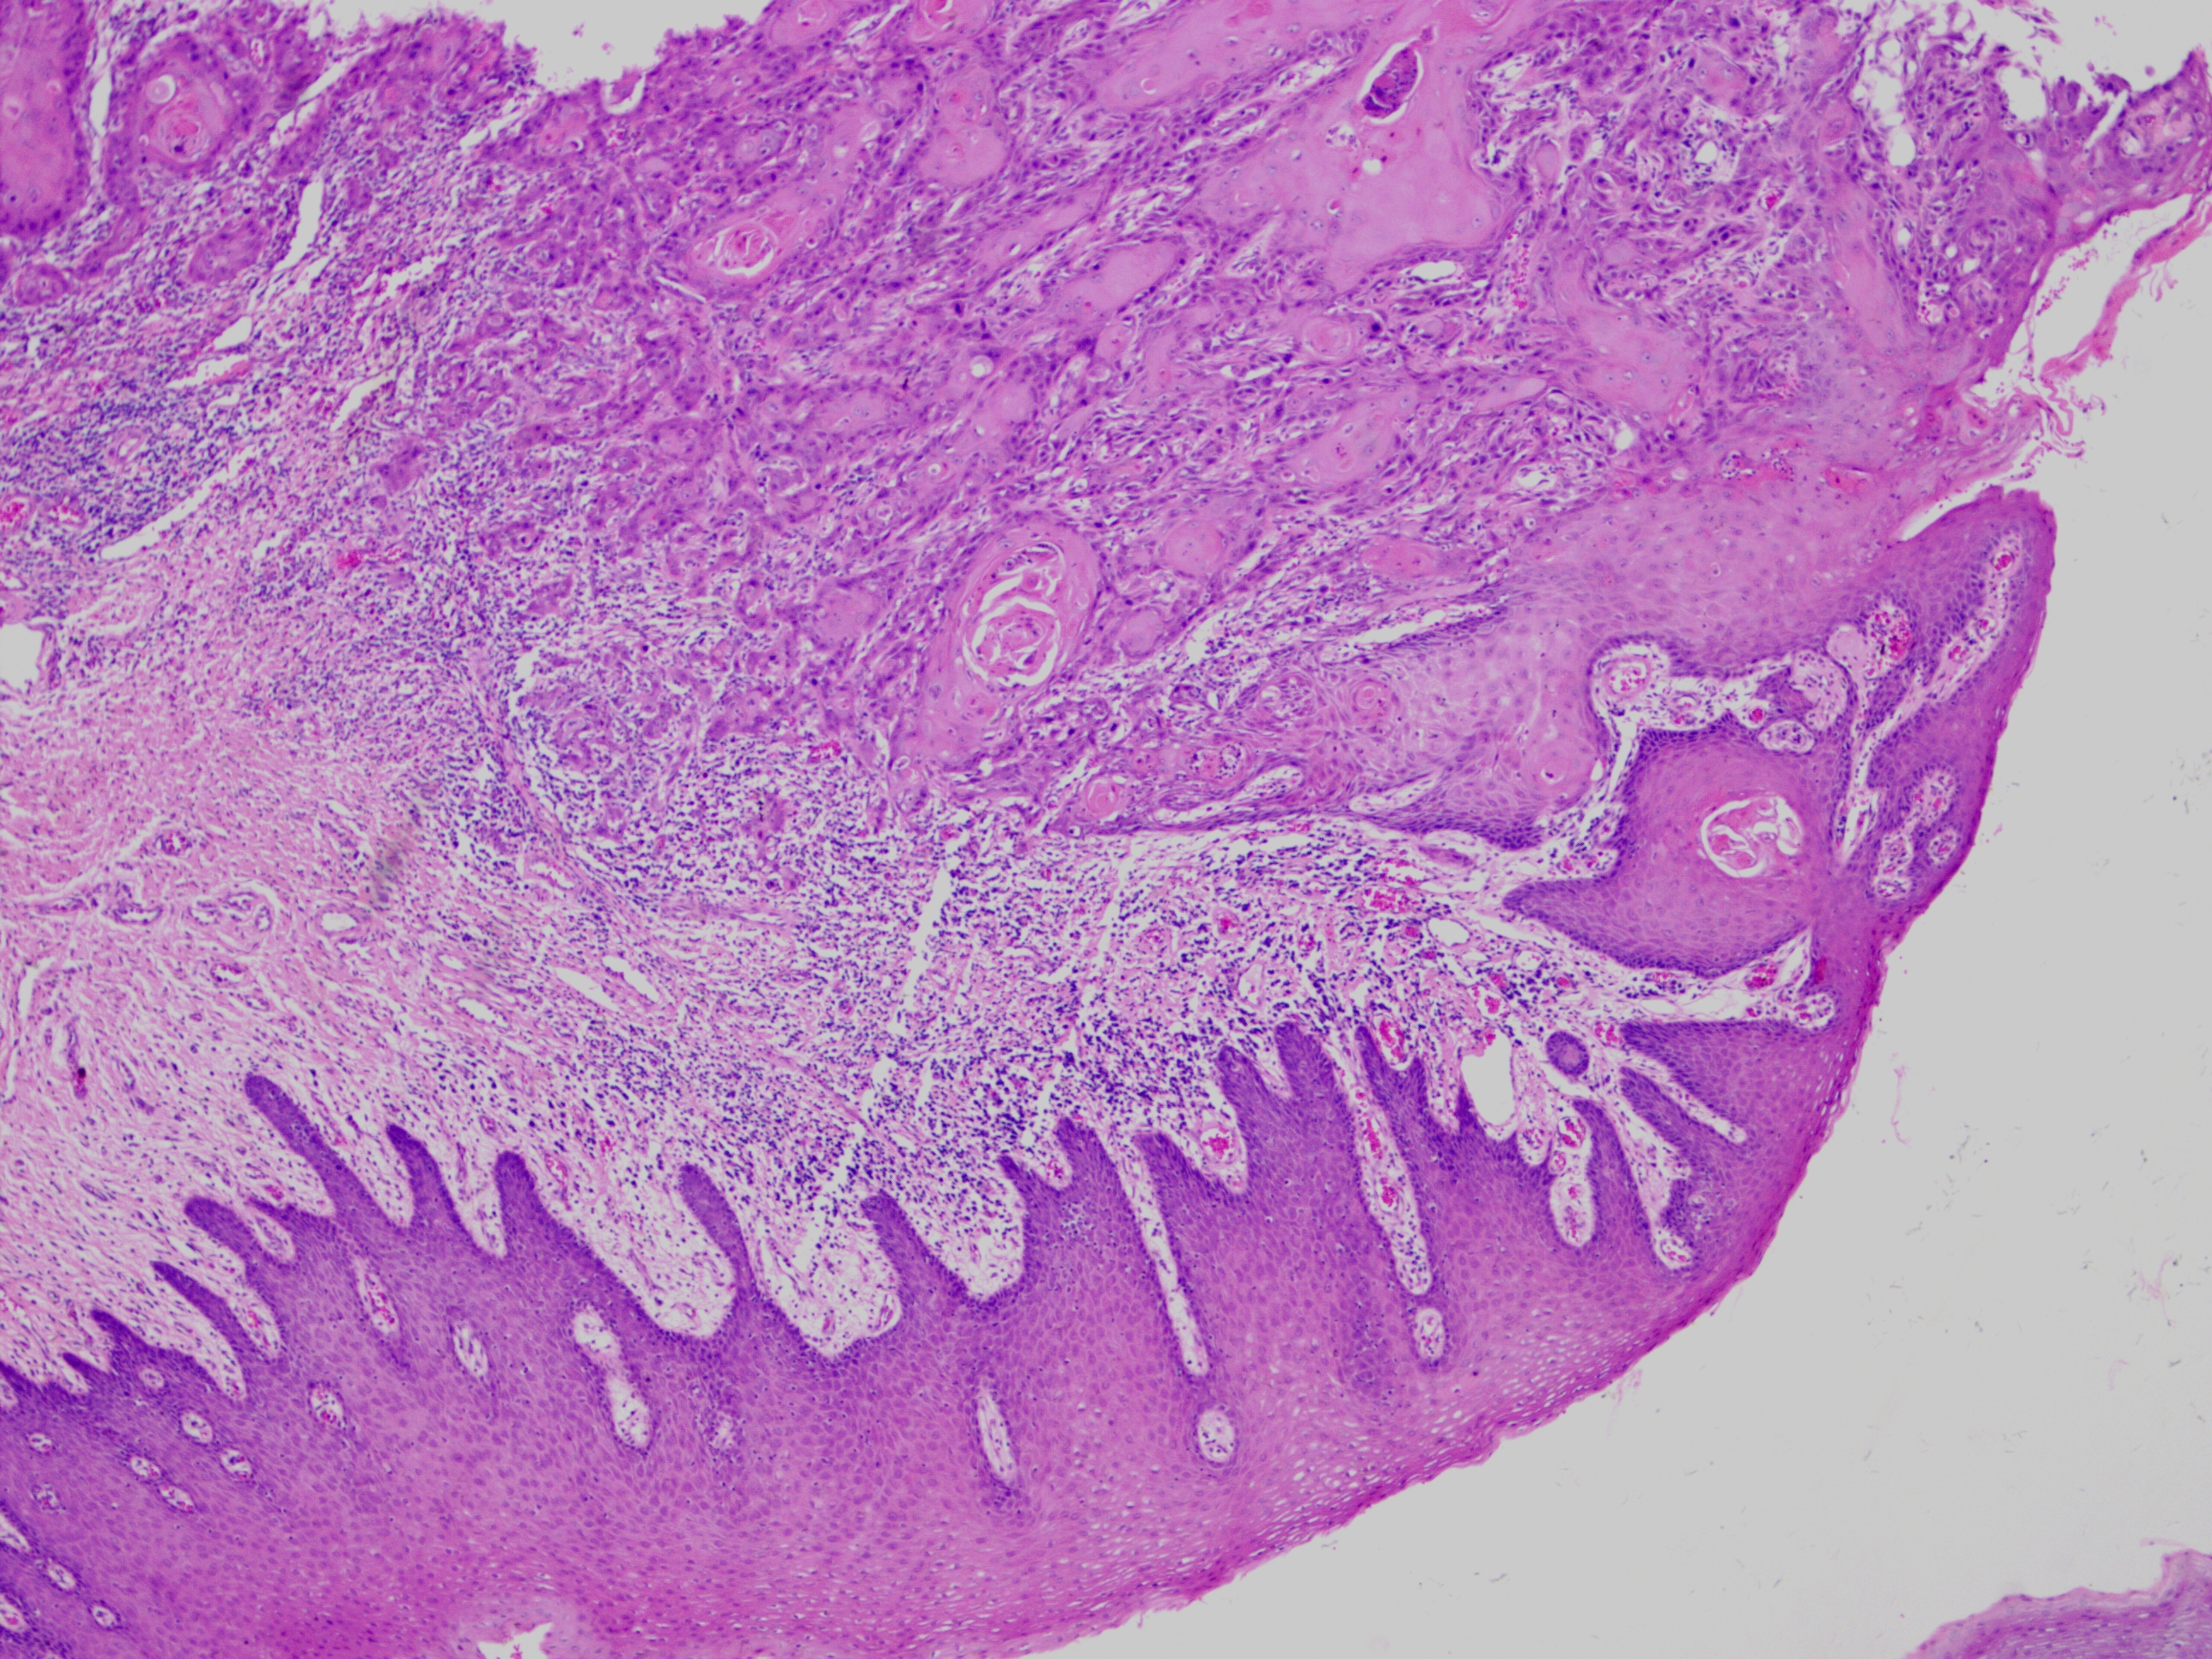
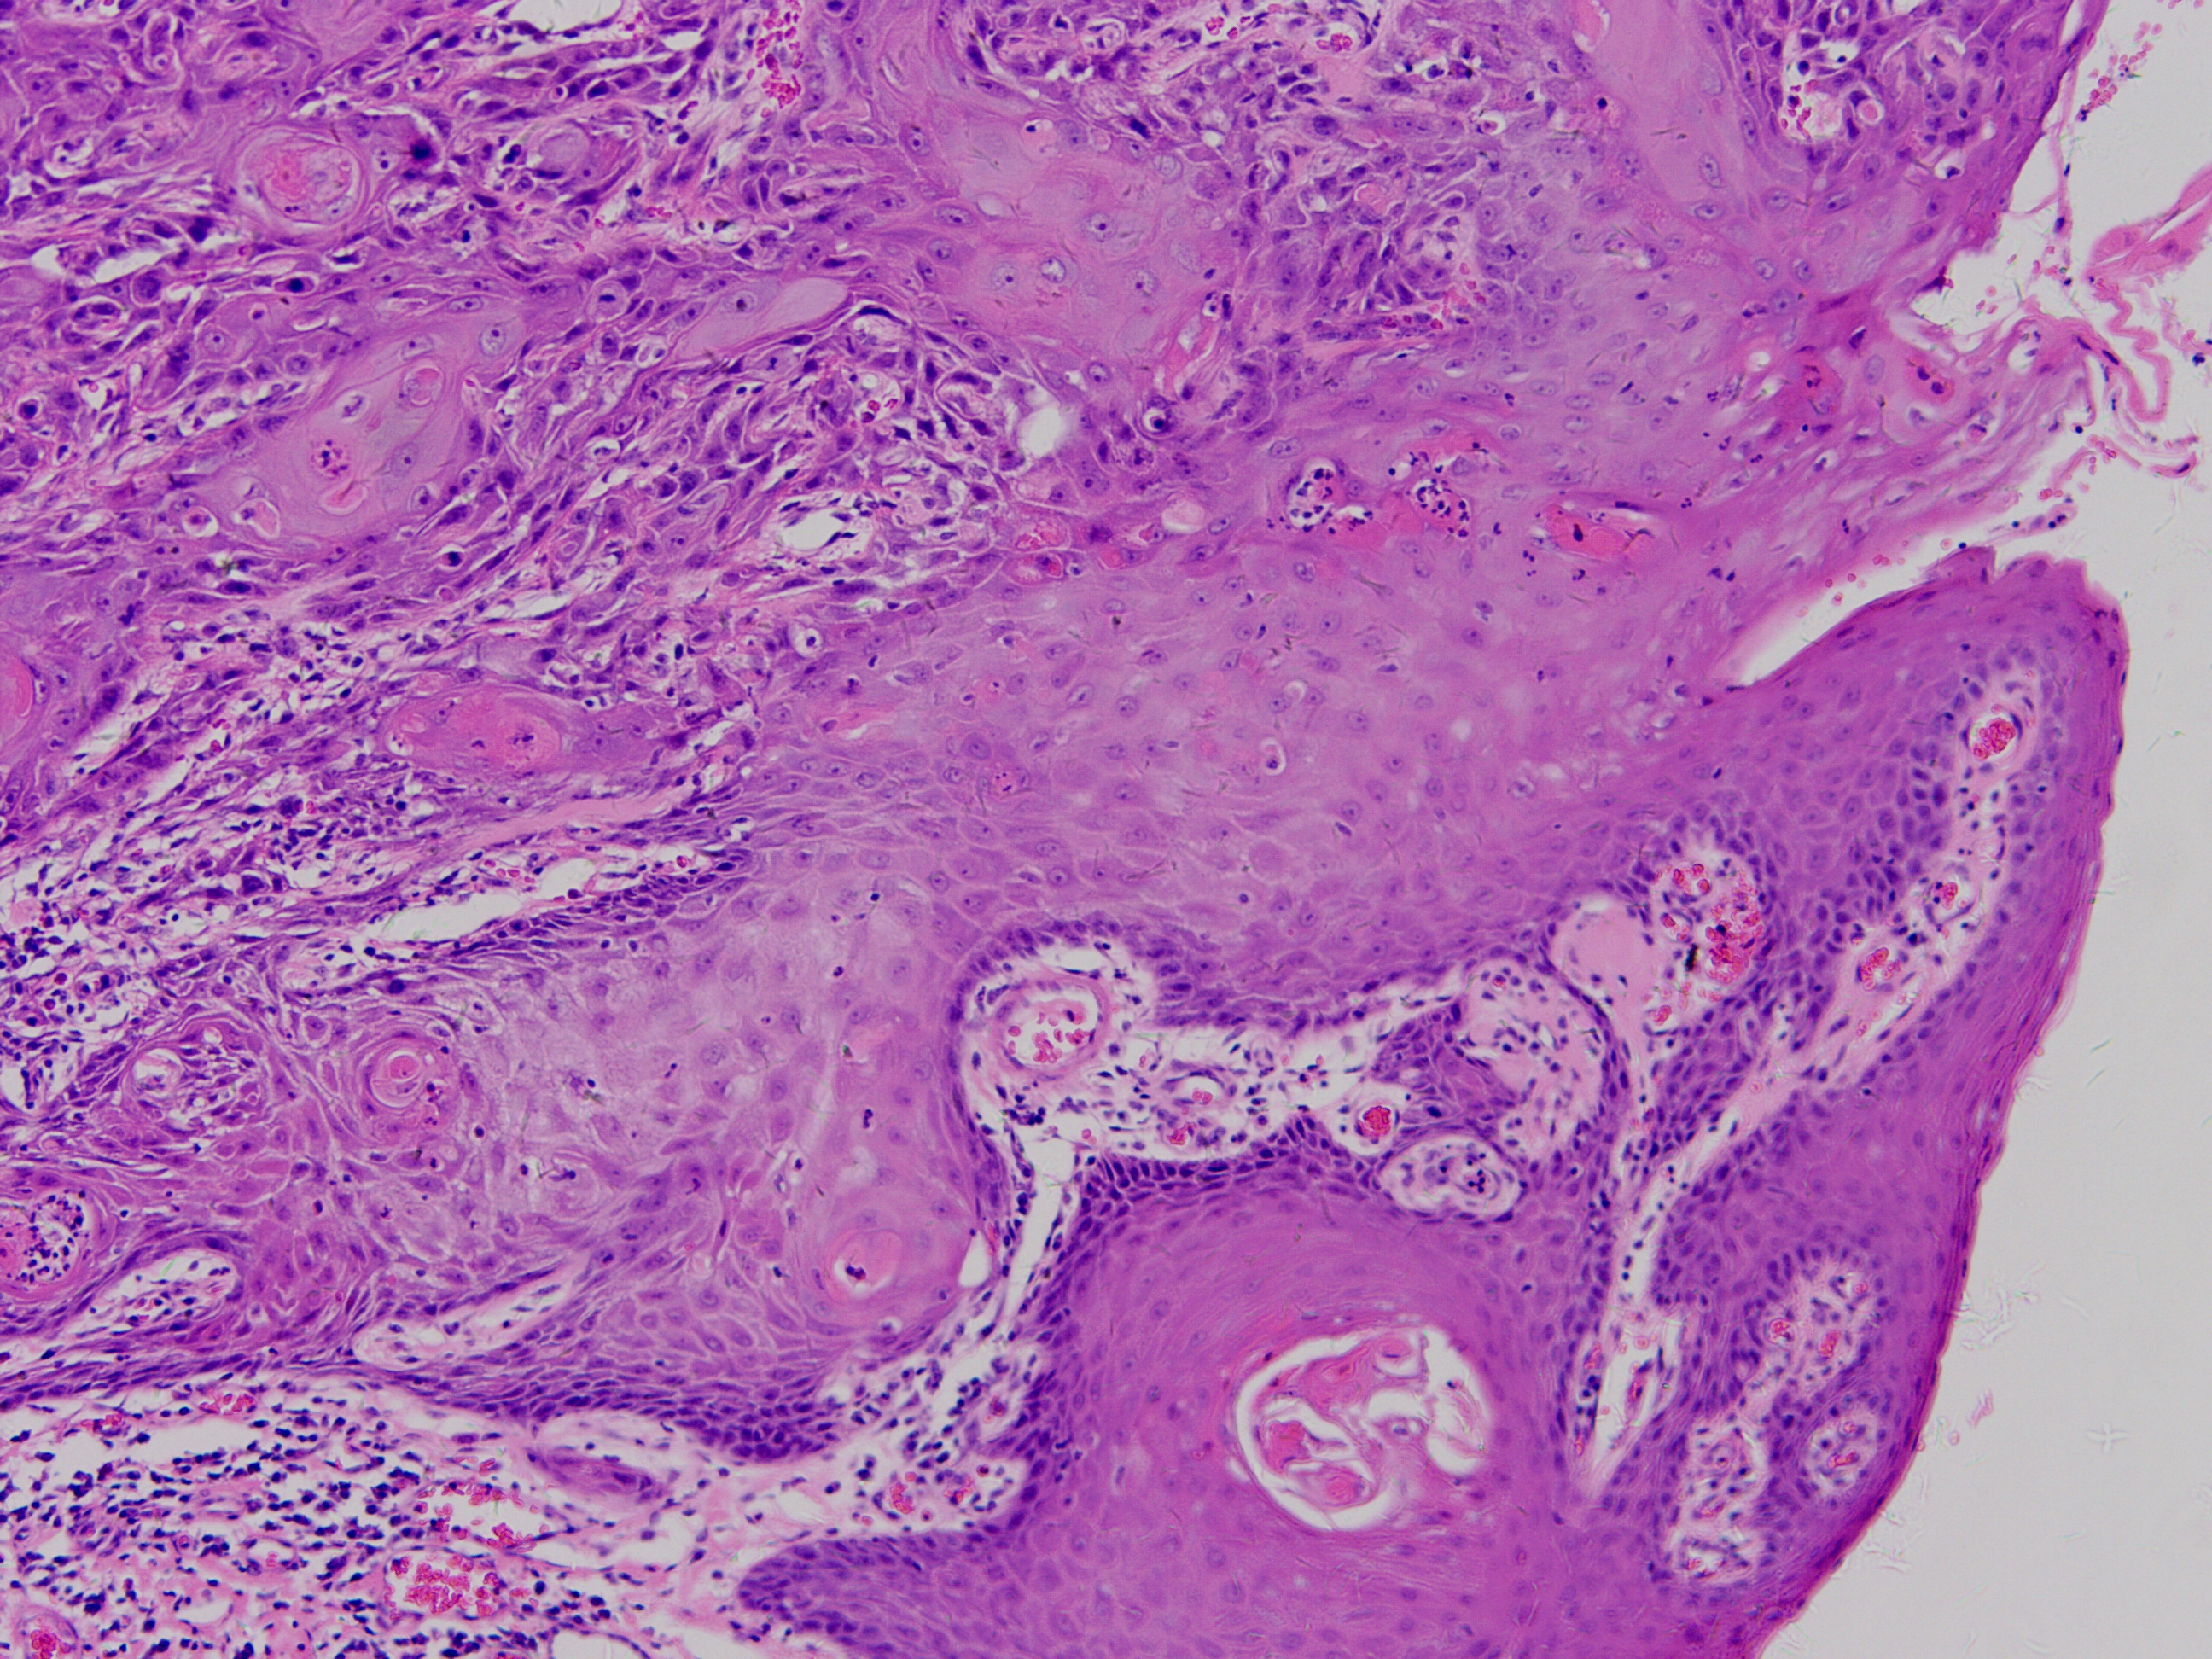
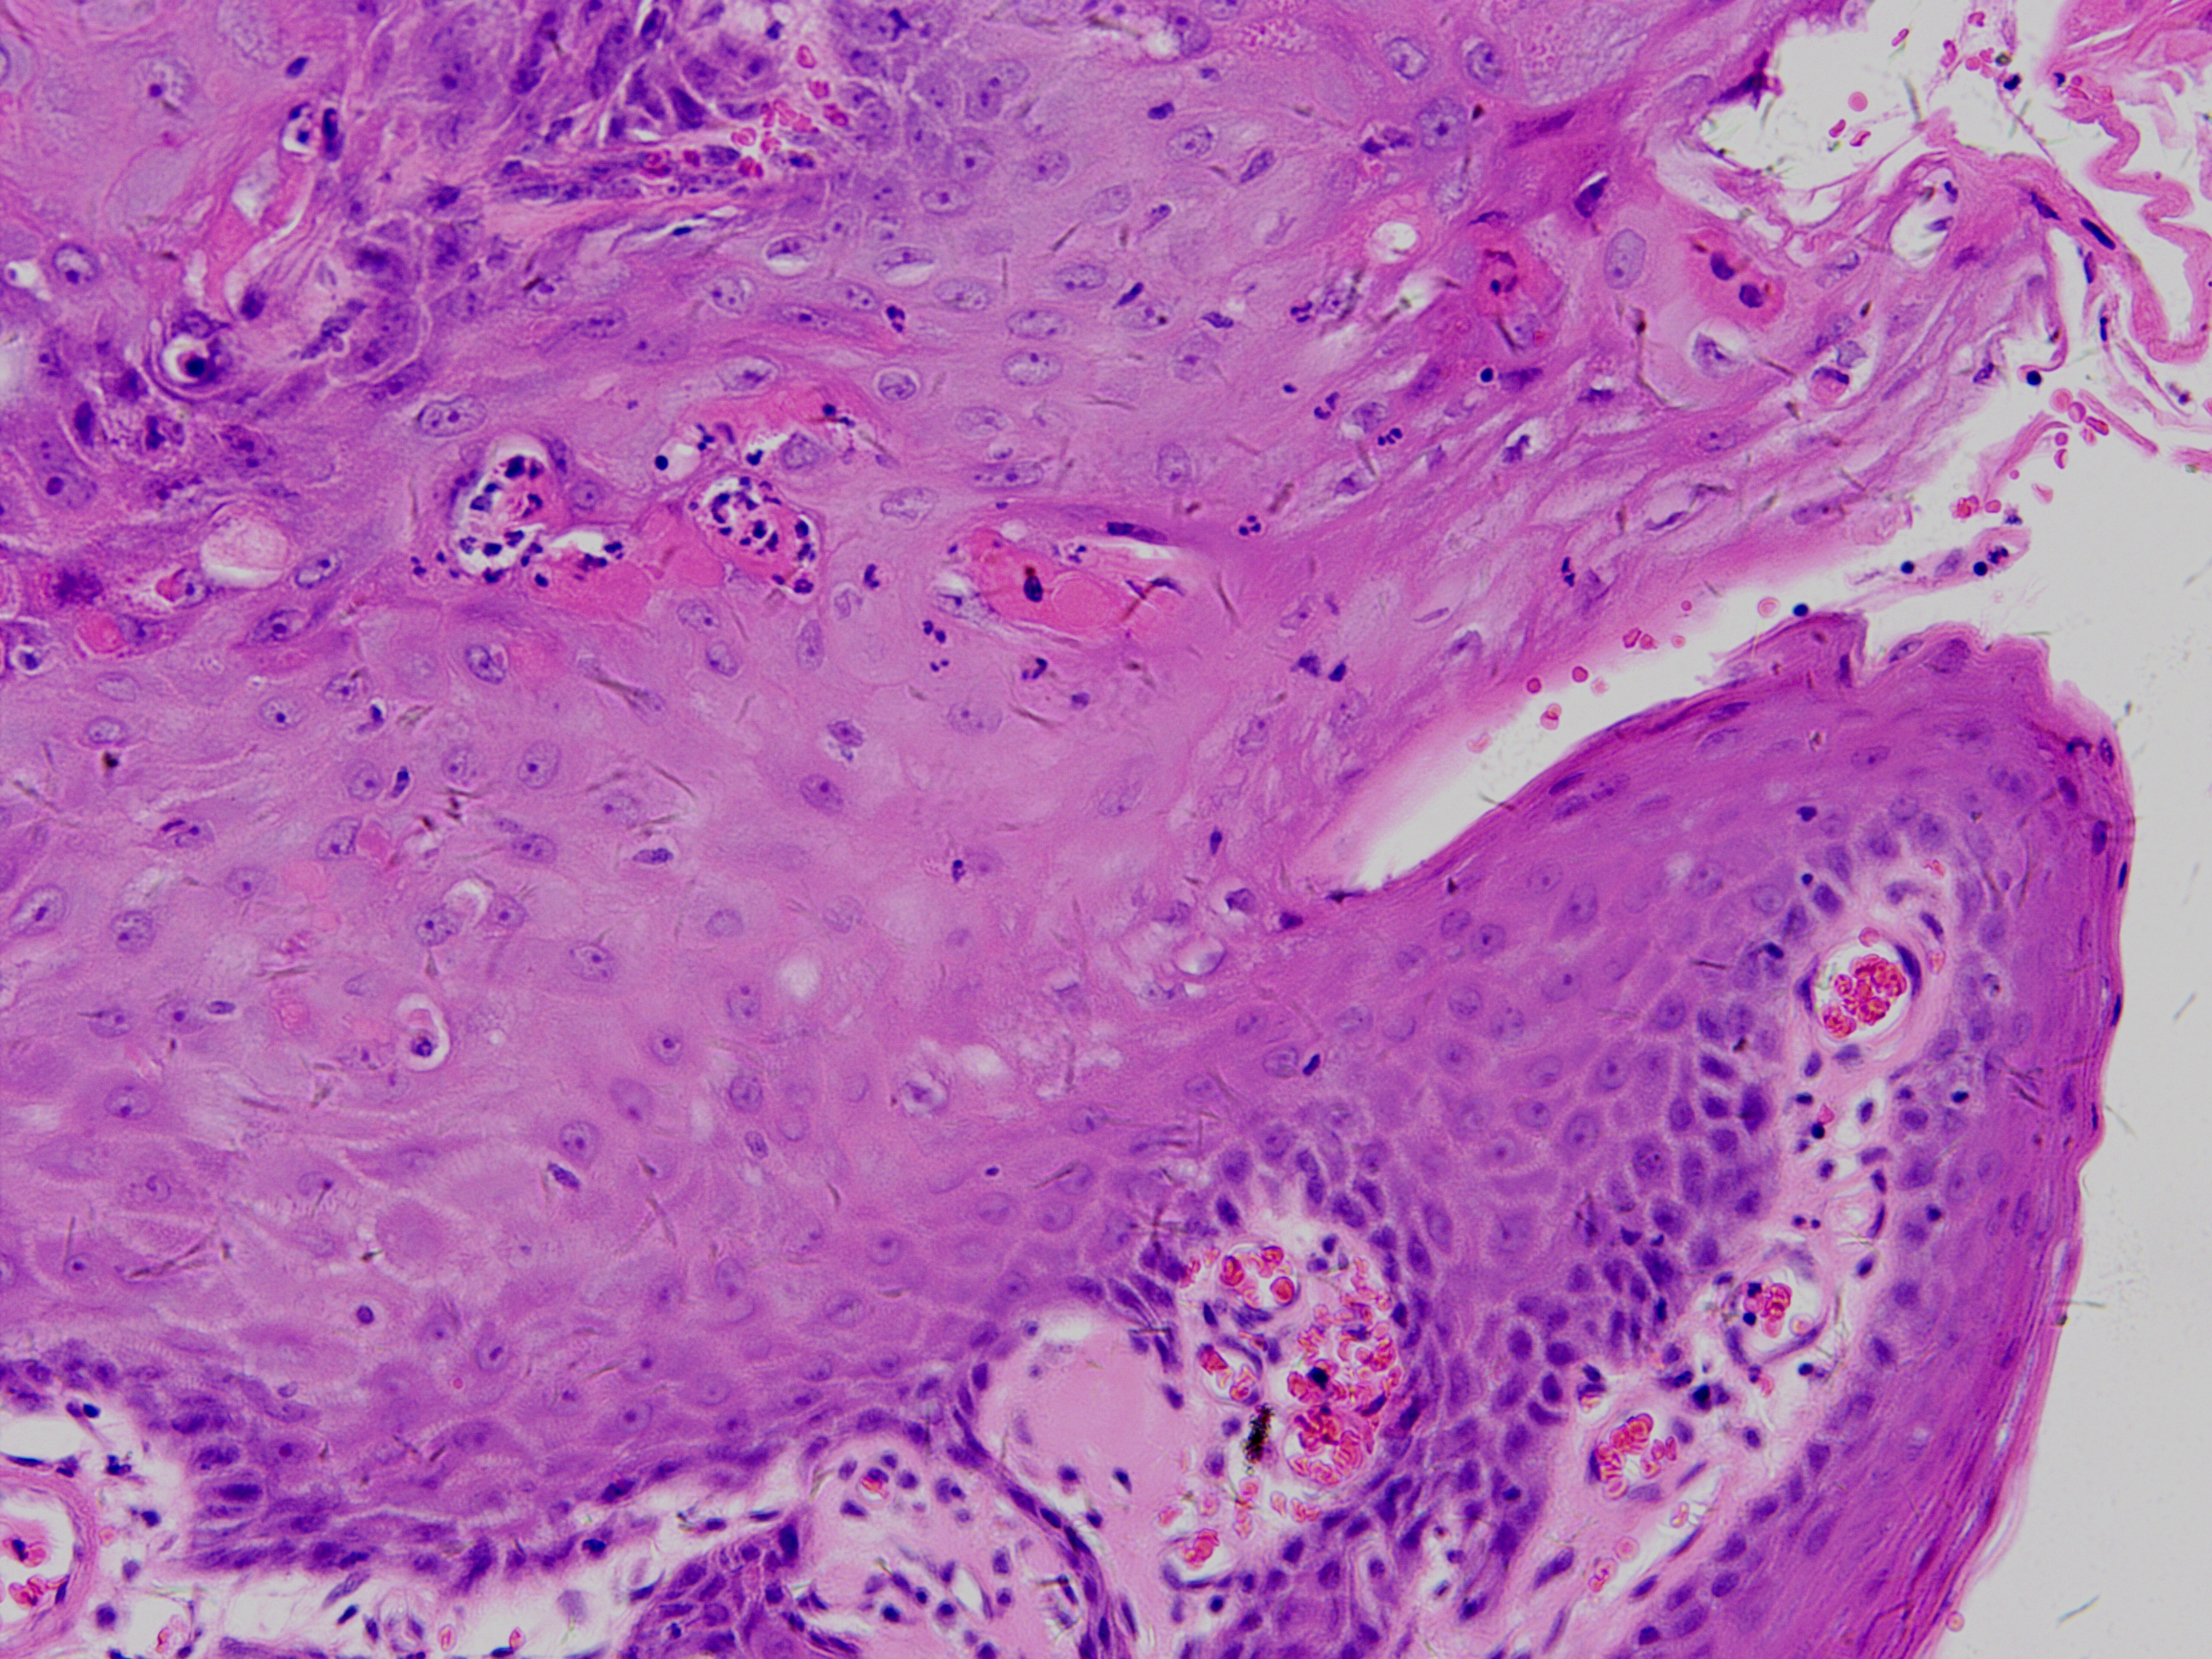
H&E section from the gingiva or jaw showing the tumor using 4x, 10x and 20x objectives, in that order.
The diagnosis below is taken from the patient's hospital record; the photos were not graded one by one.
Diagnosis: squamous cell carcinoma
Histologic grade: well differentiated